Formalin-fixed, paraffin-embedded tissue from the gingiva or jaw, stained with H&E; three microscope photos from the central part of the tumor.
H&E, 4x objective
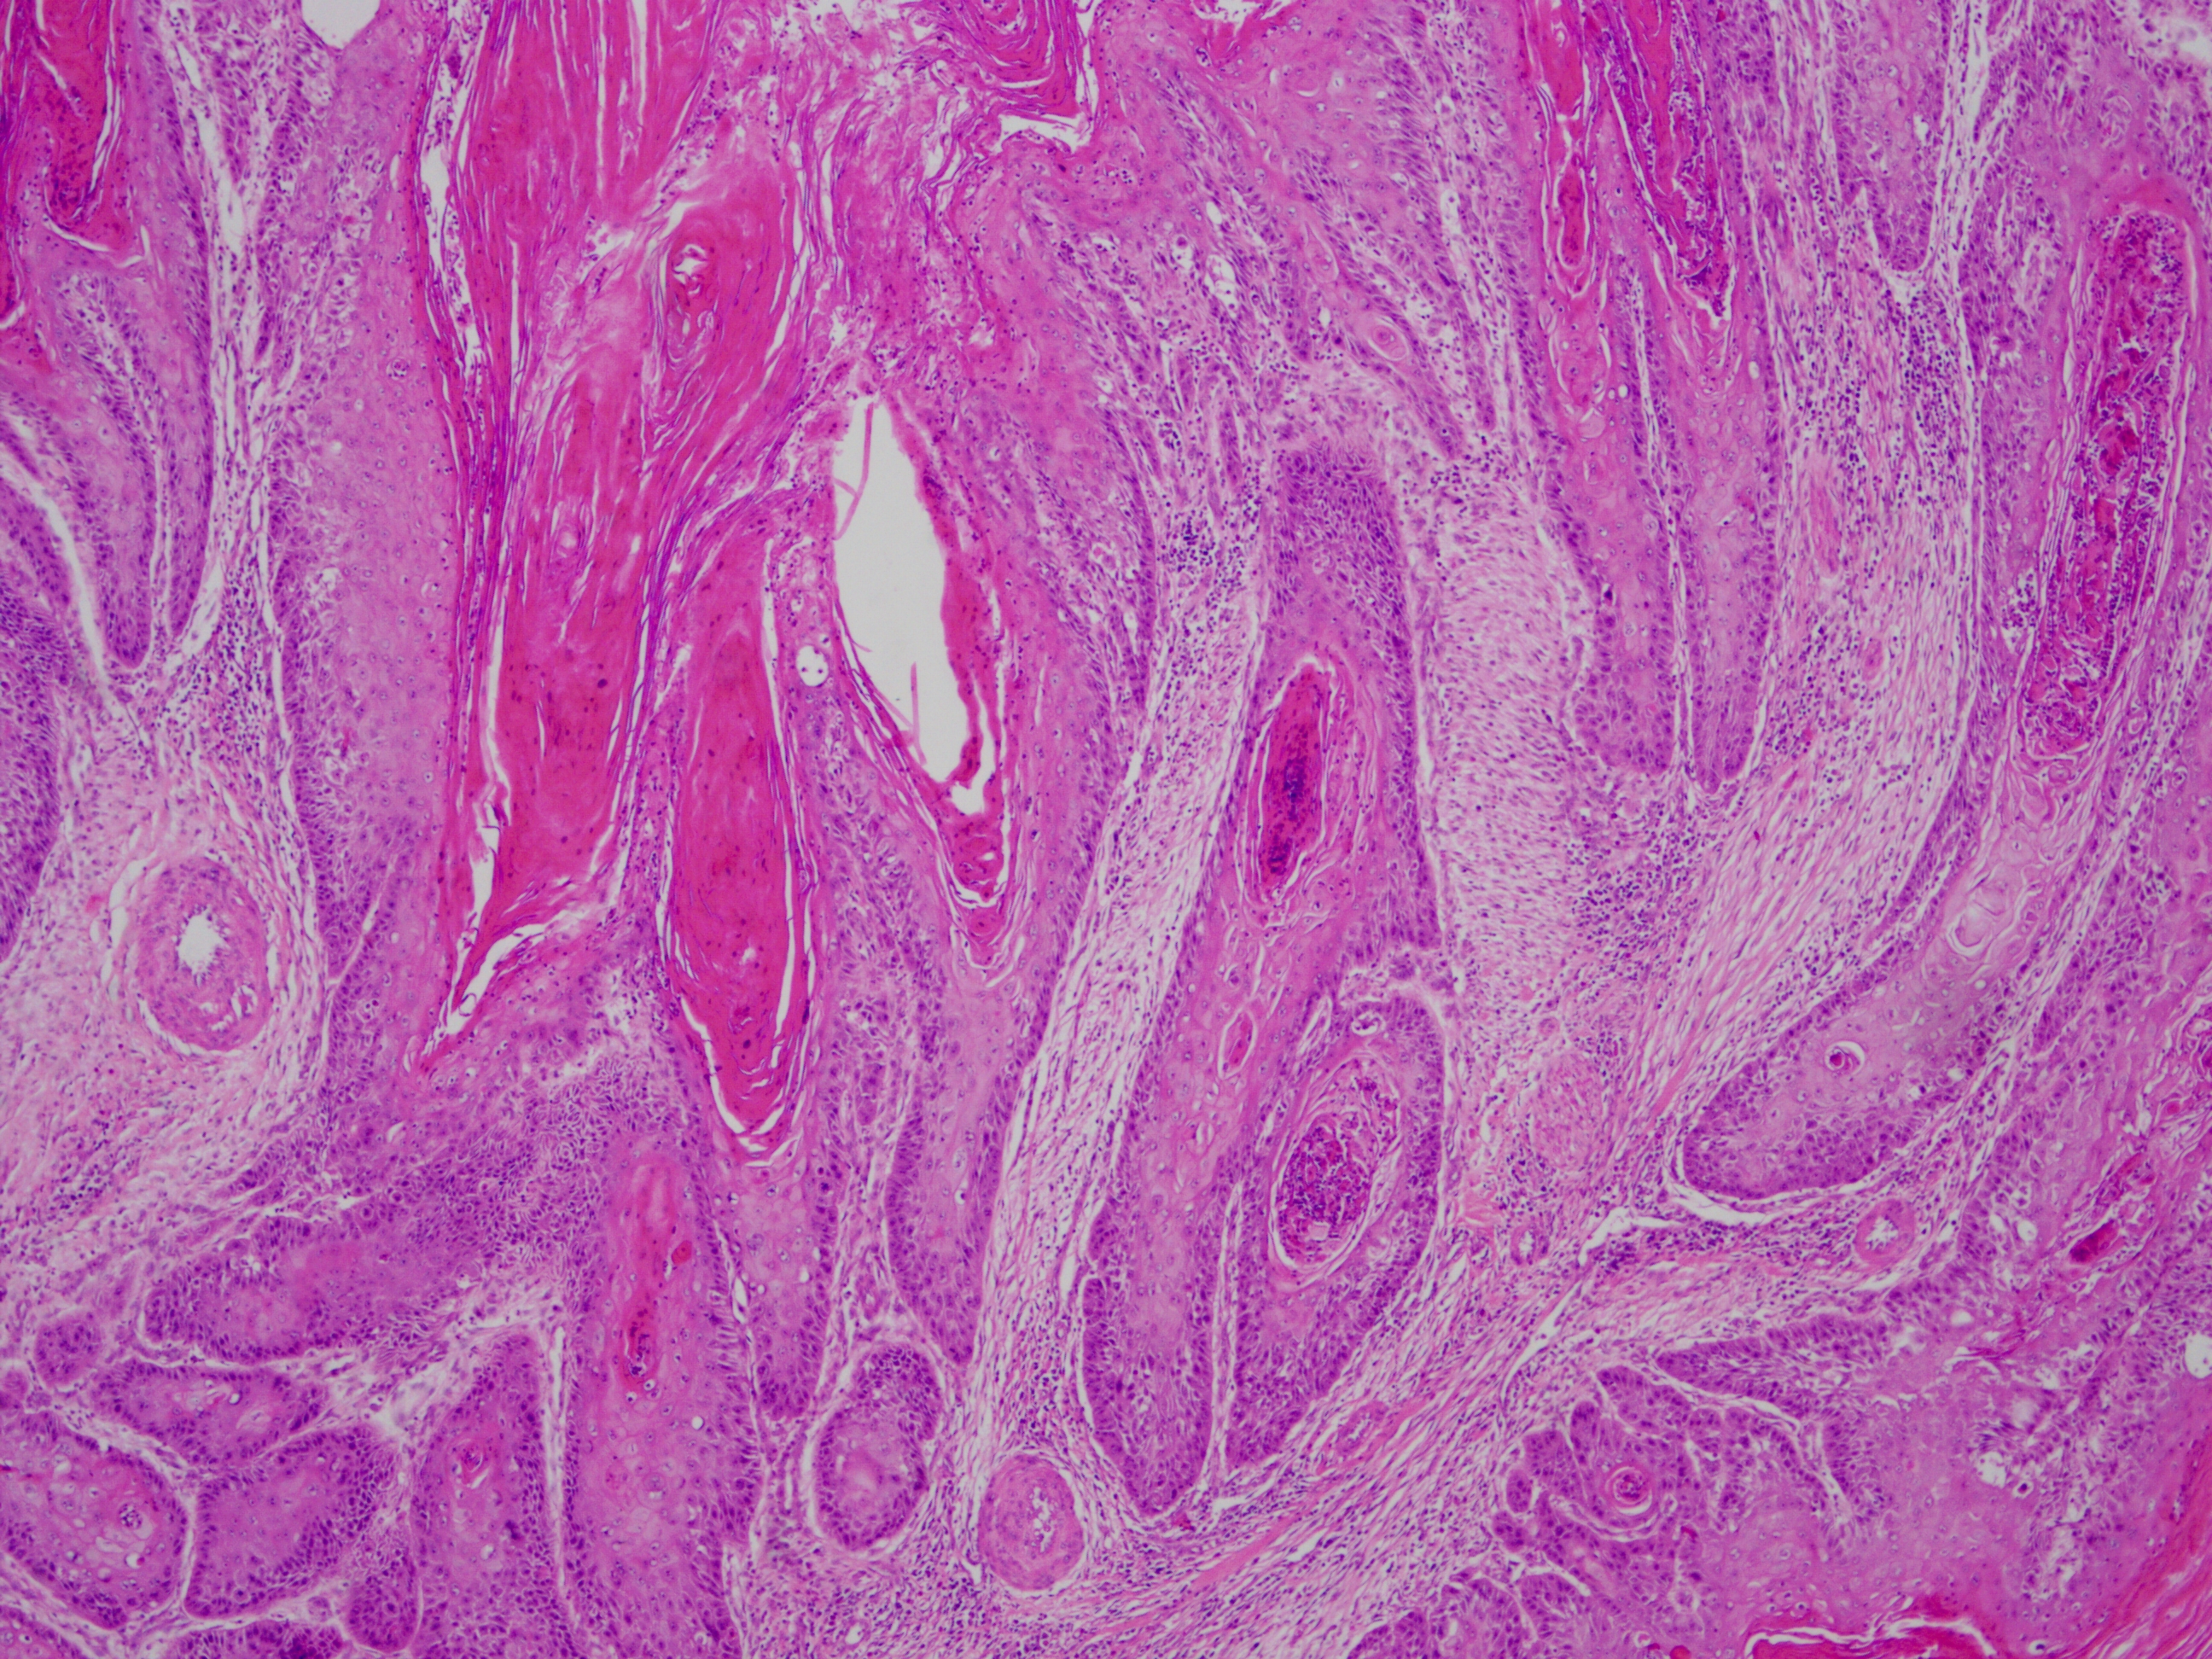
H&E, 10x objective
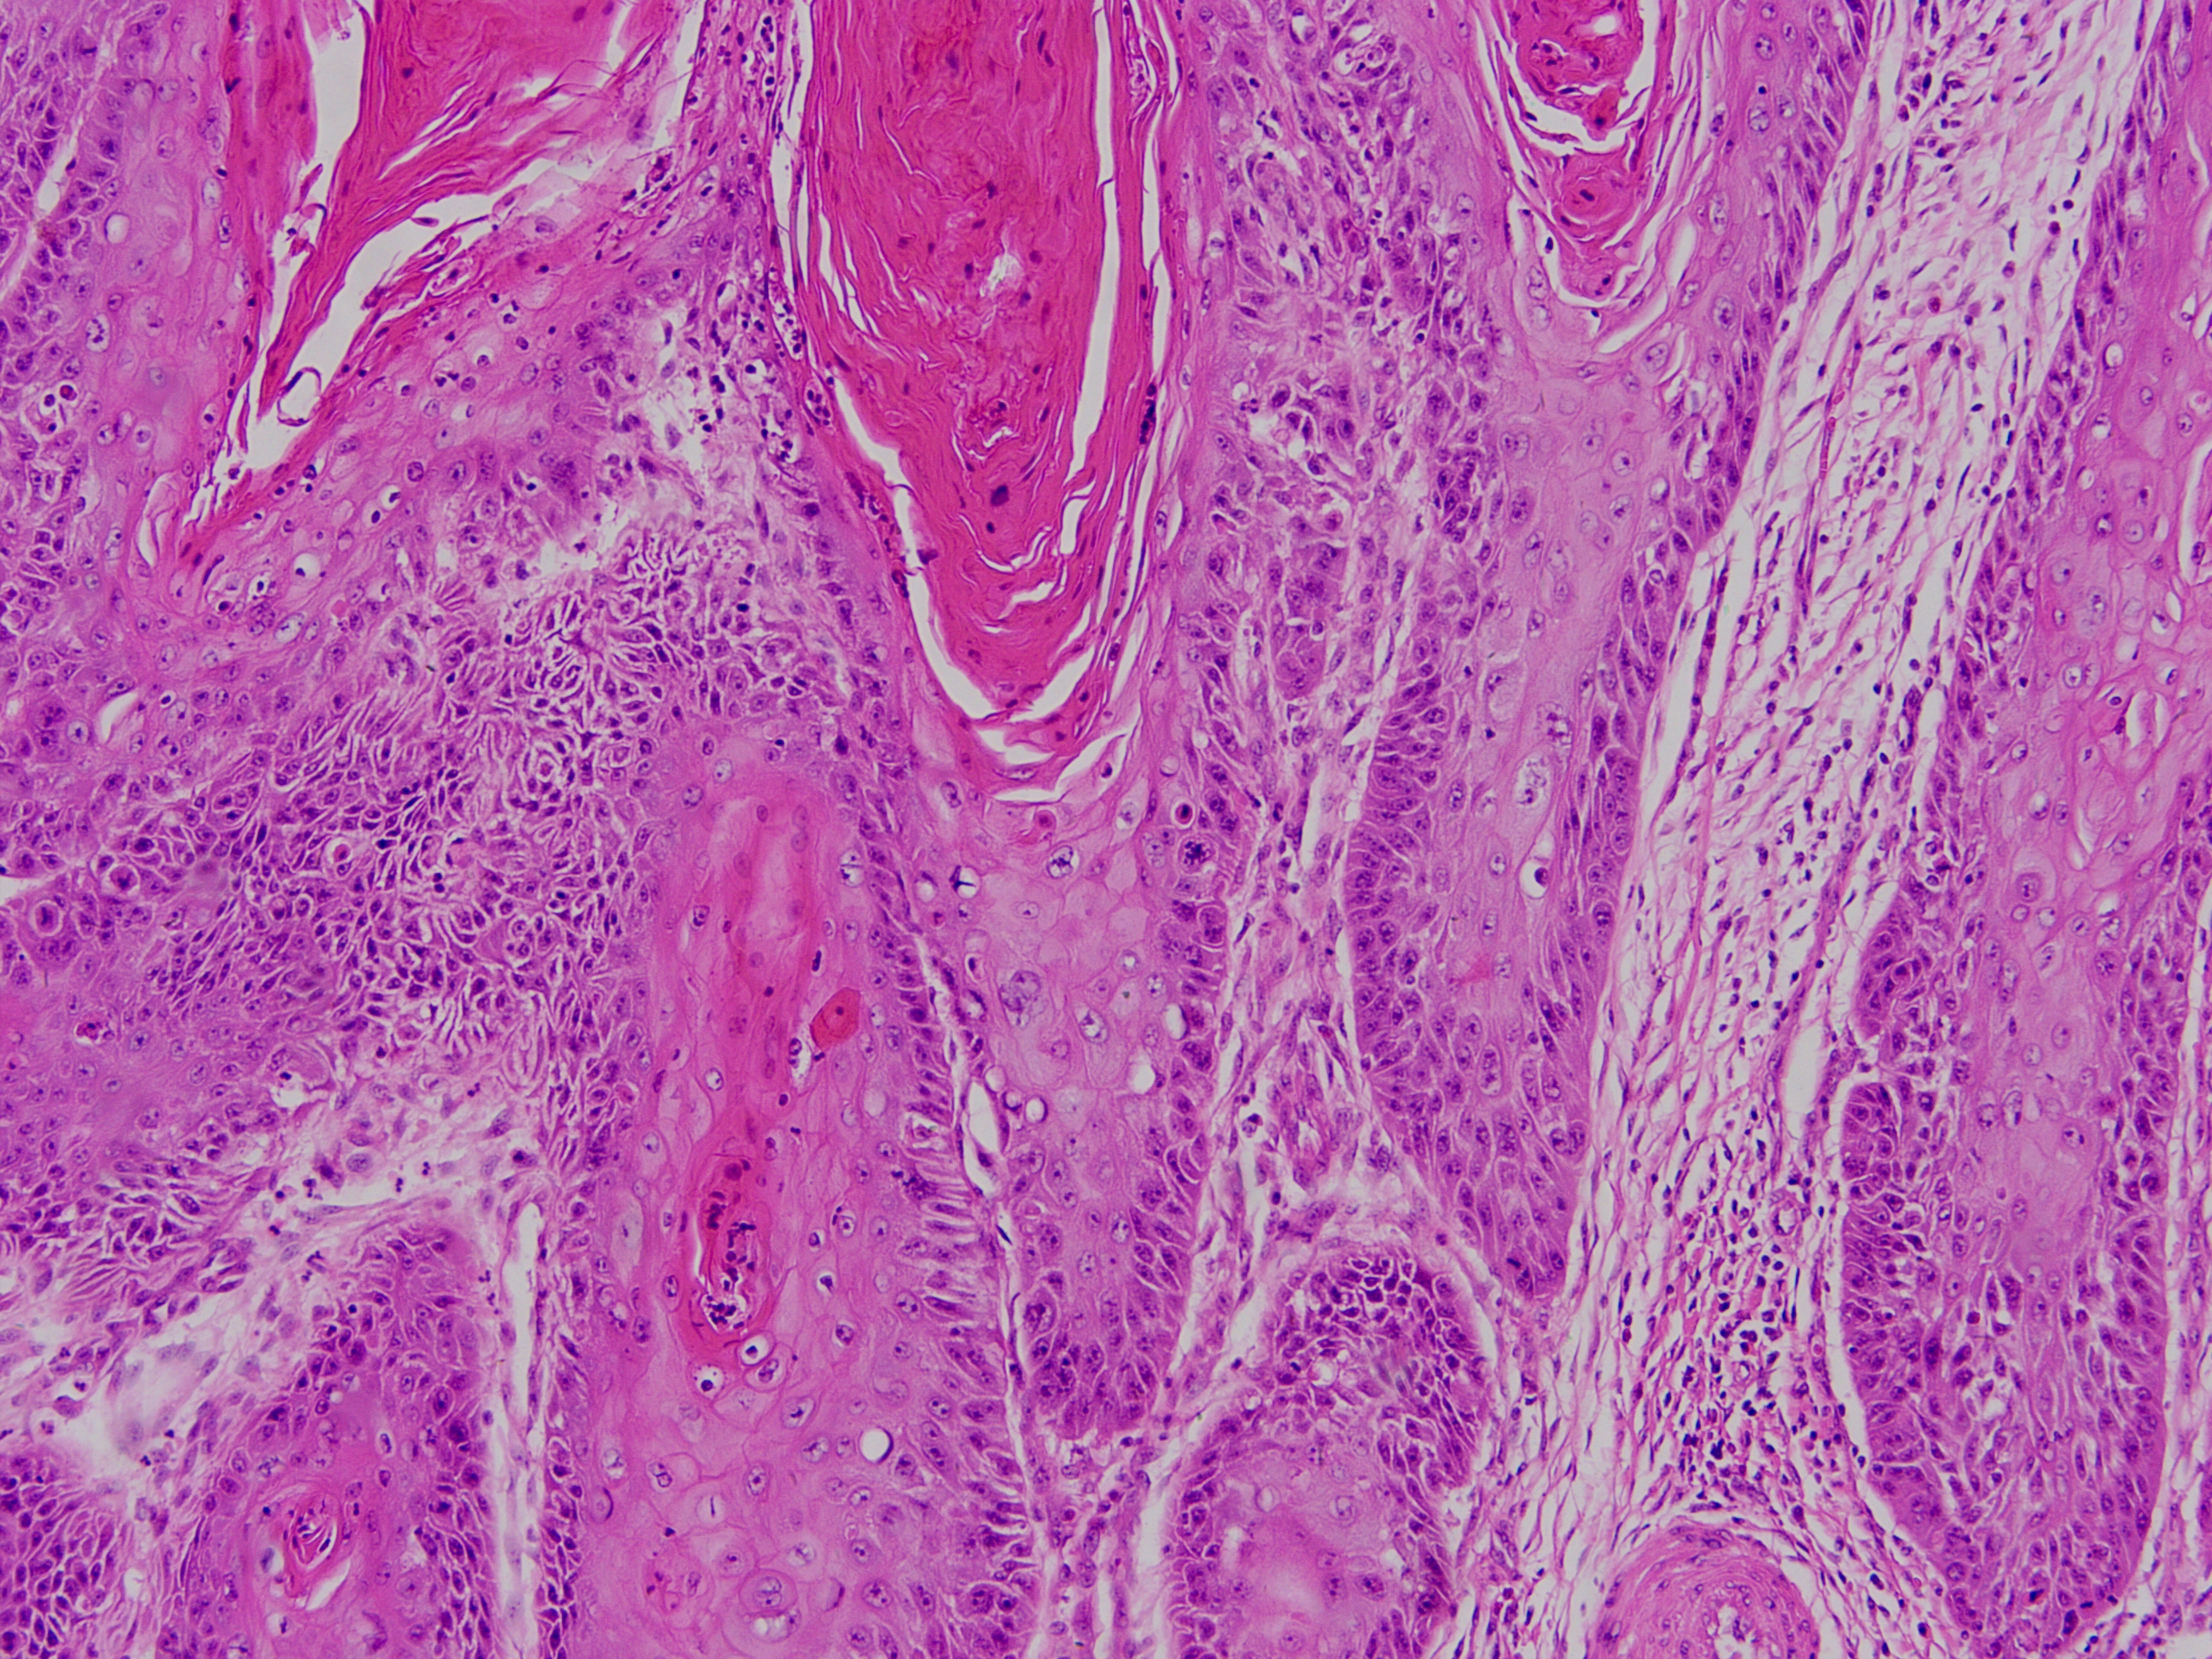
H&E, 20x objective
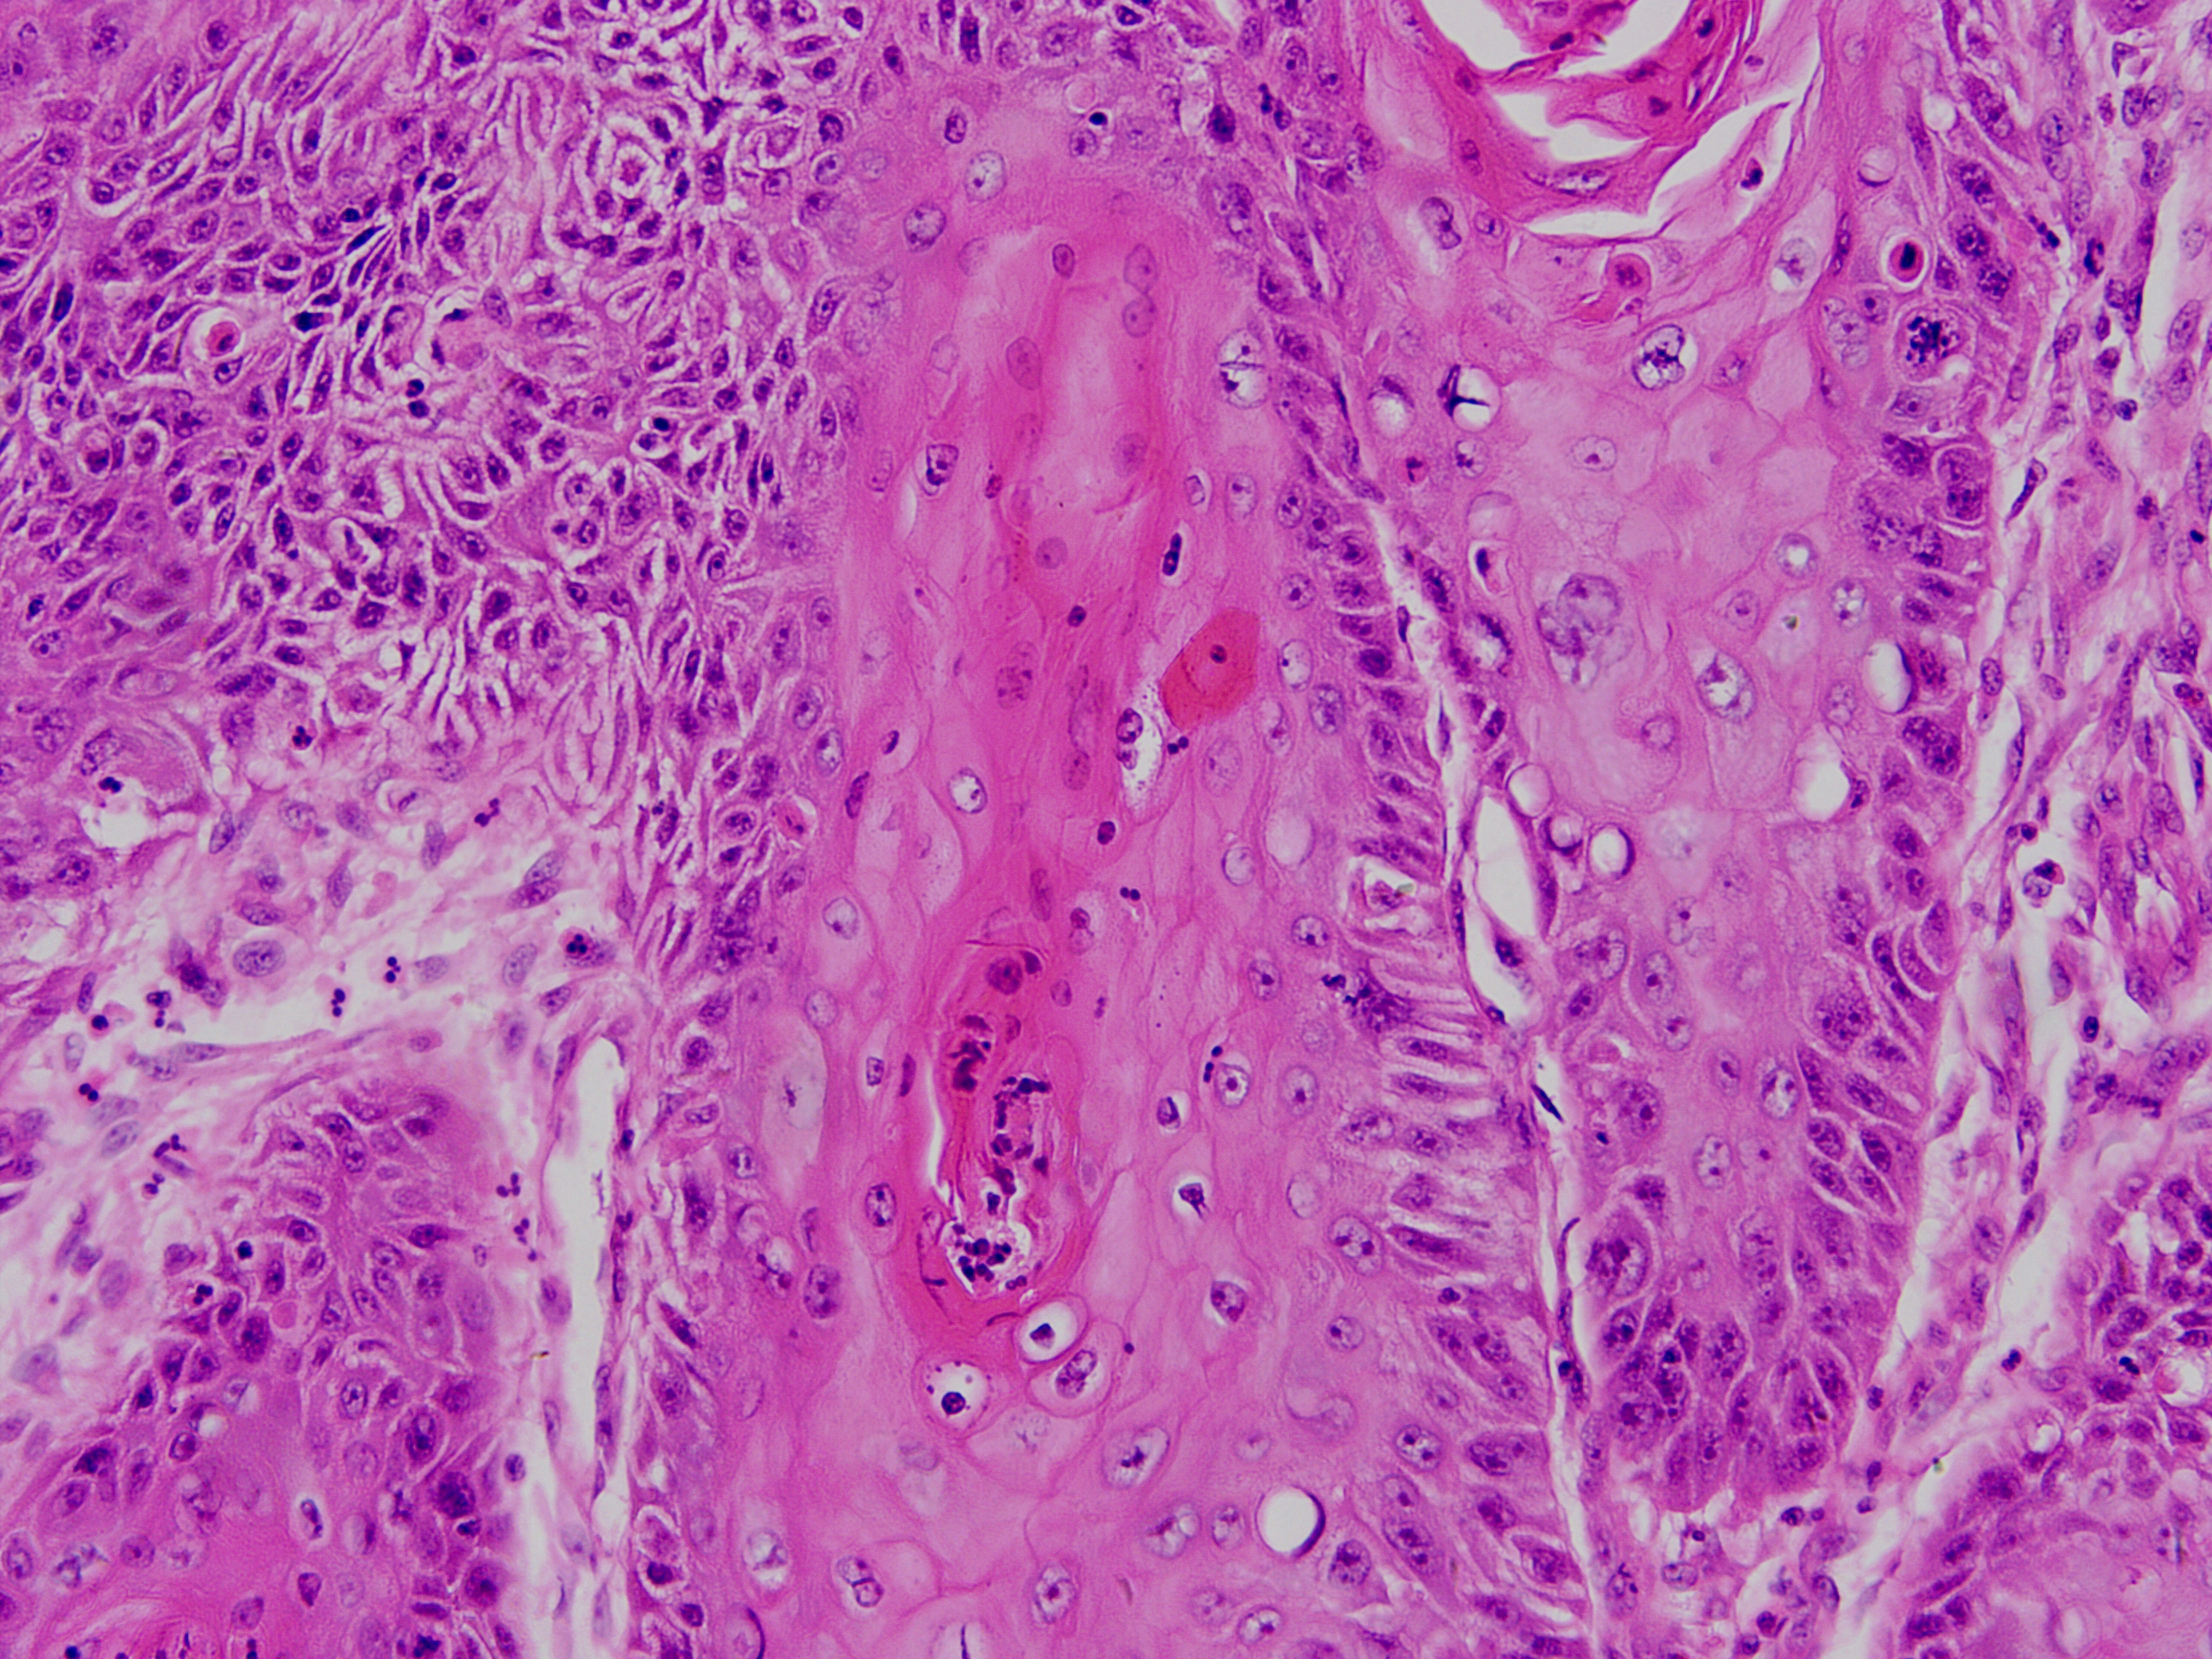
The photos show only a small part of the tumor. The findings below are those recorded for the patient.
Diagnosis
Well differentiated oral squamous cell carcinoma.
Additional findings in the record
The record notes lymph node metastasis. There is no record of perineural invasion or vascular invasion. The resection margin was recorded as clear of tumor.